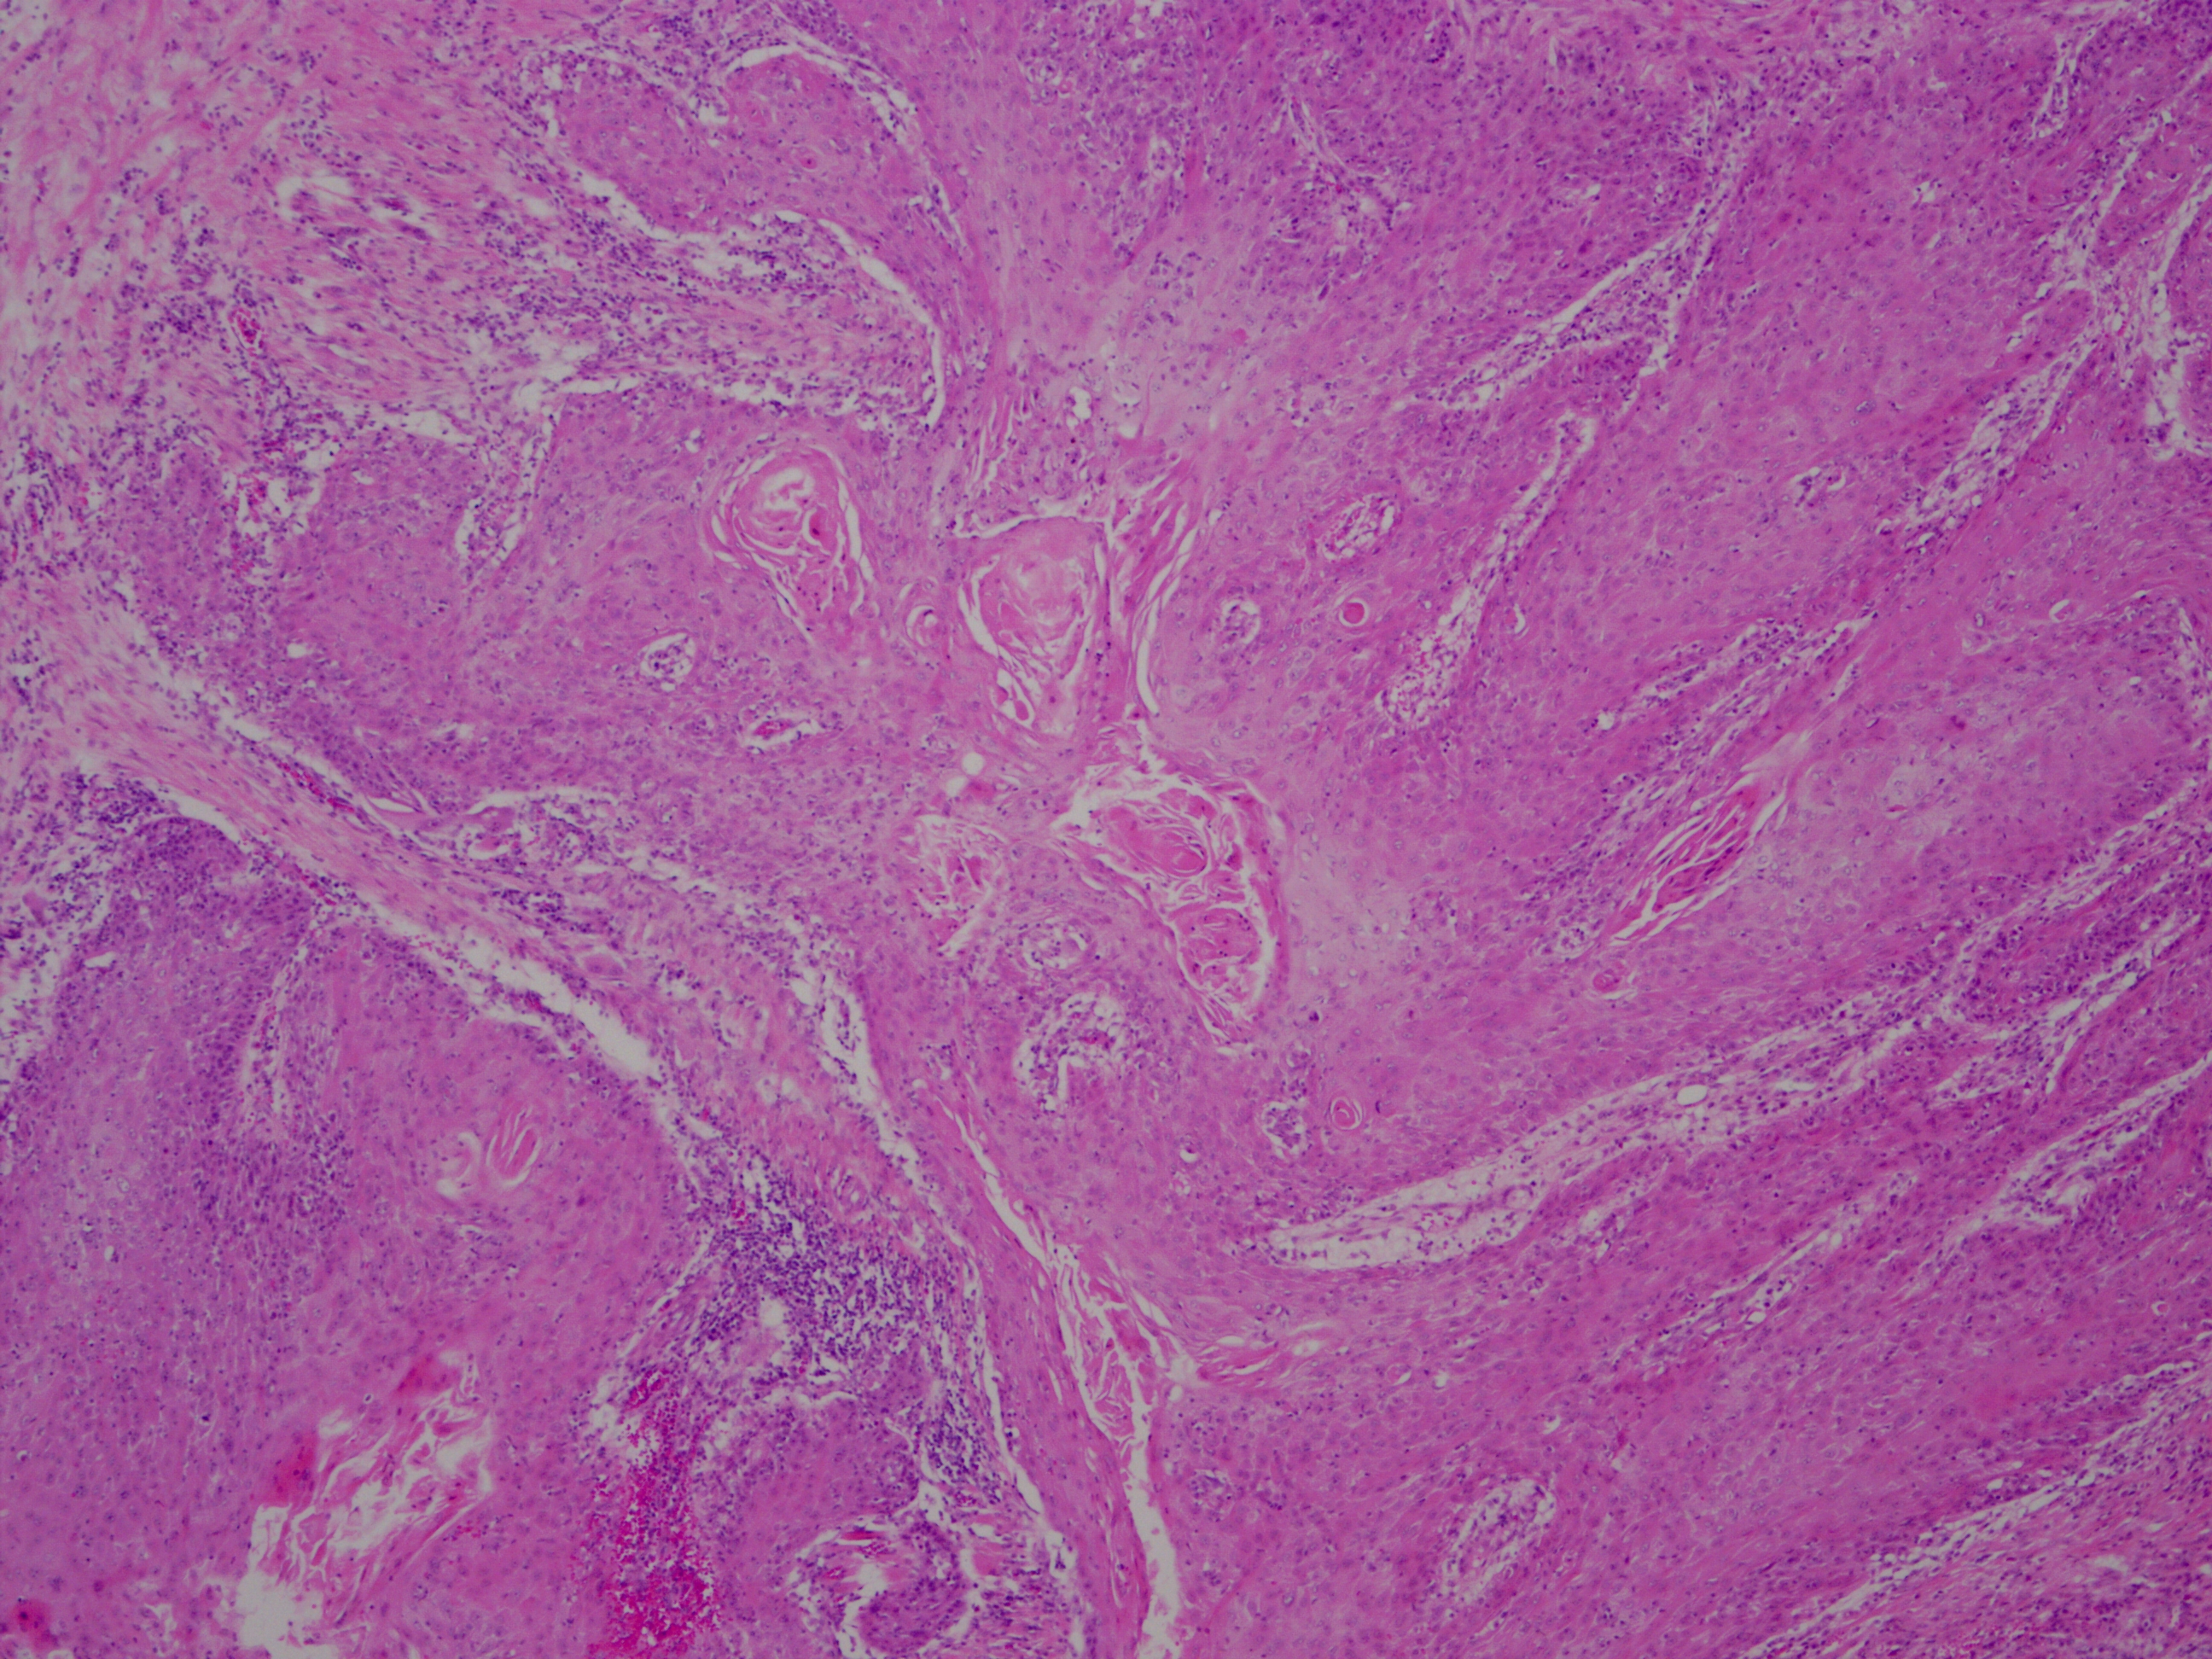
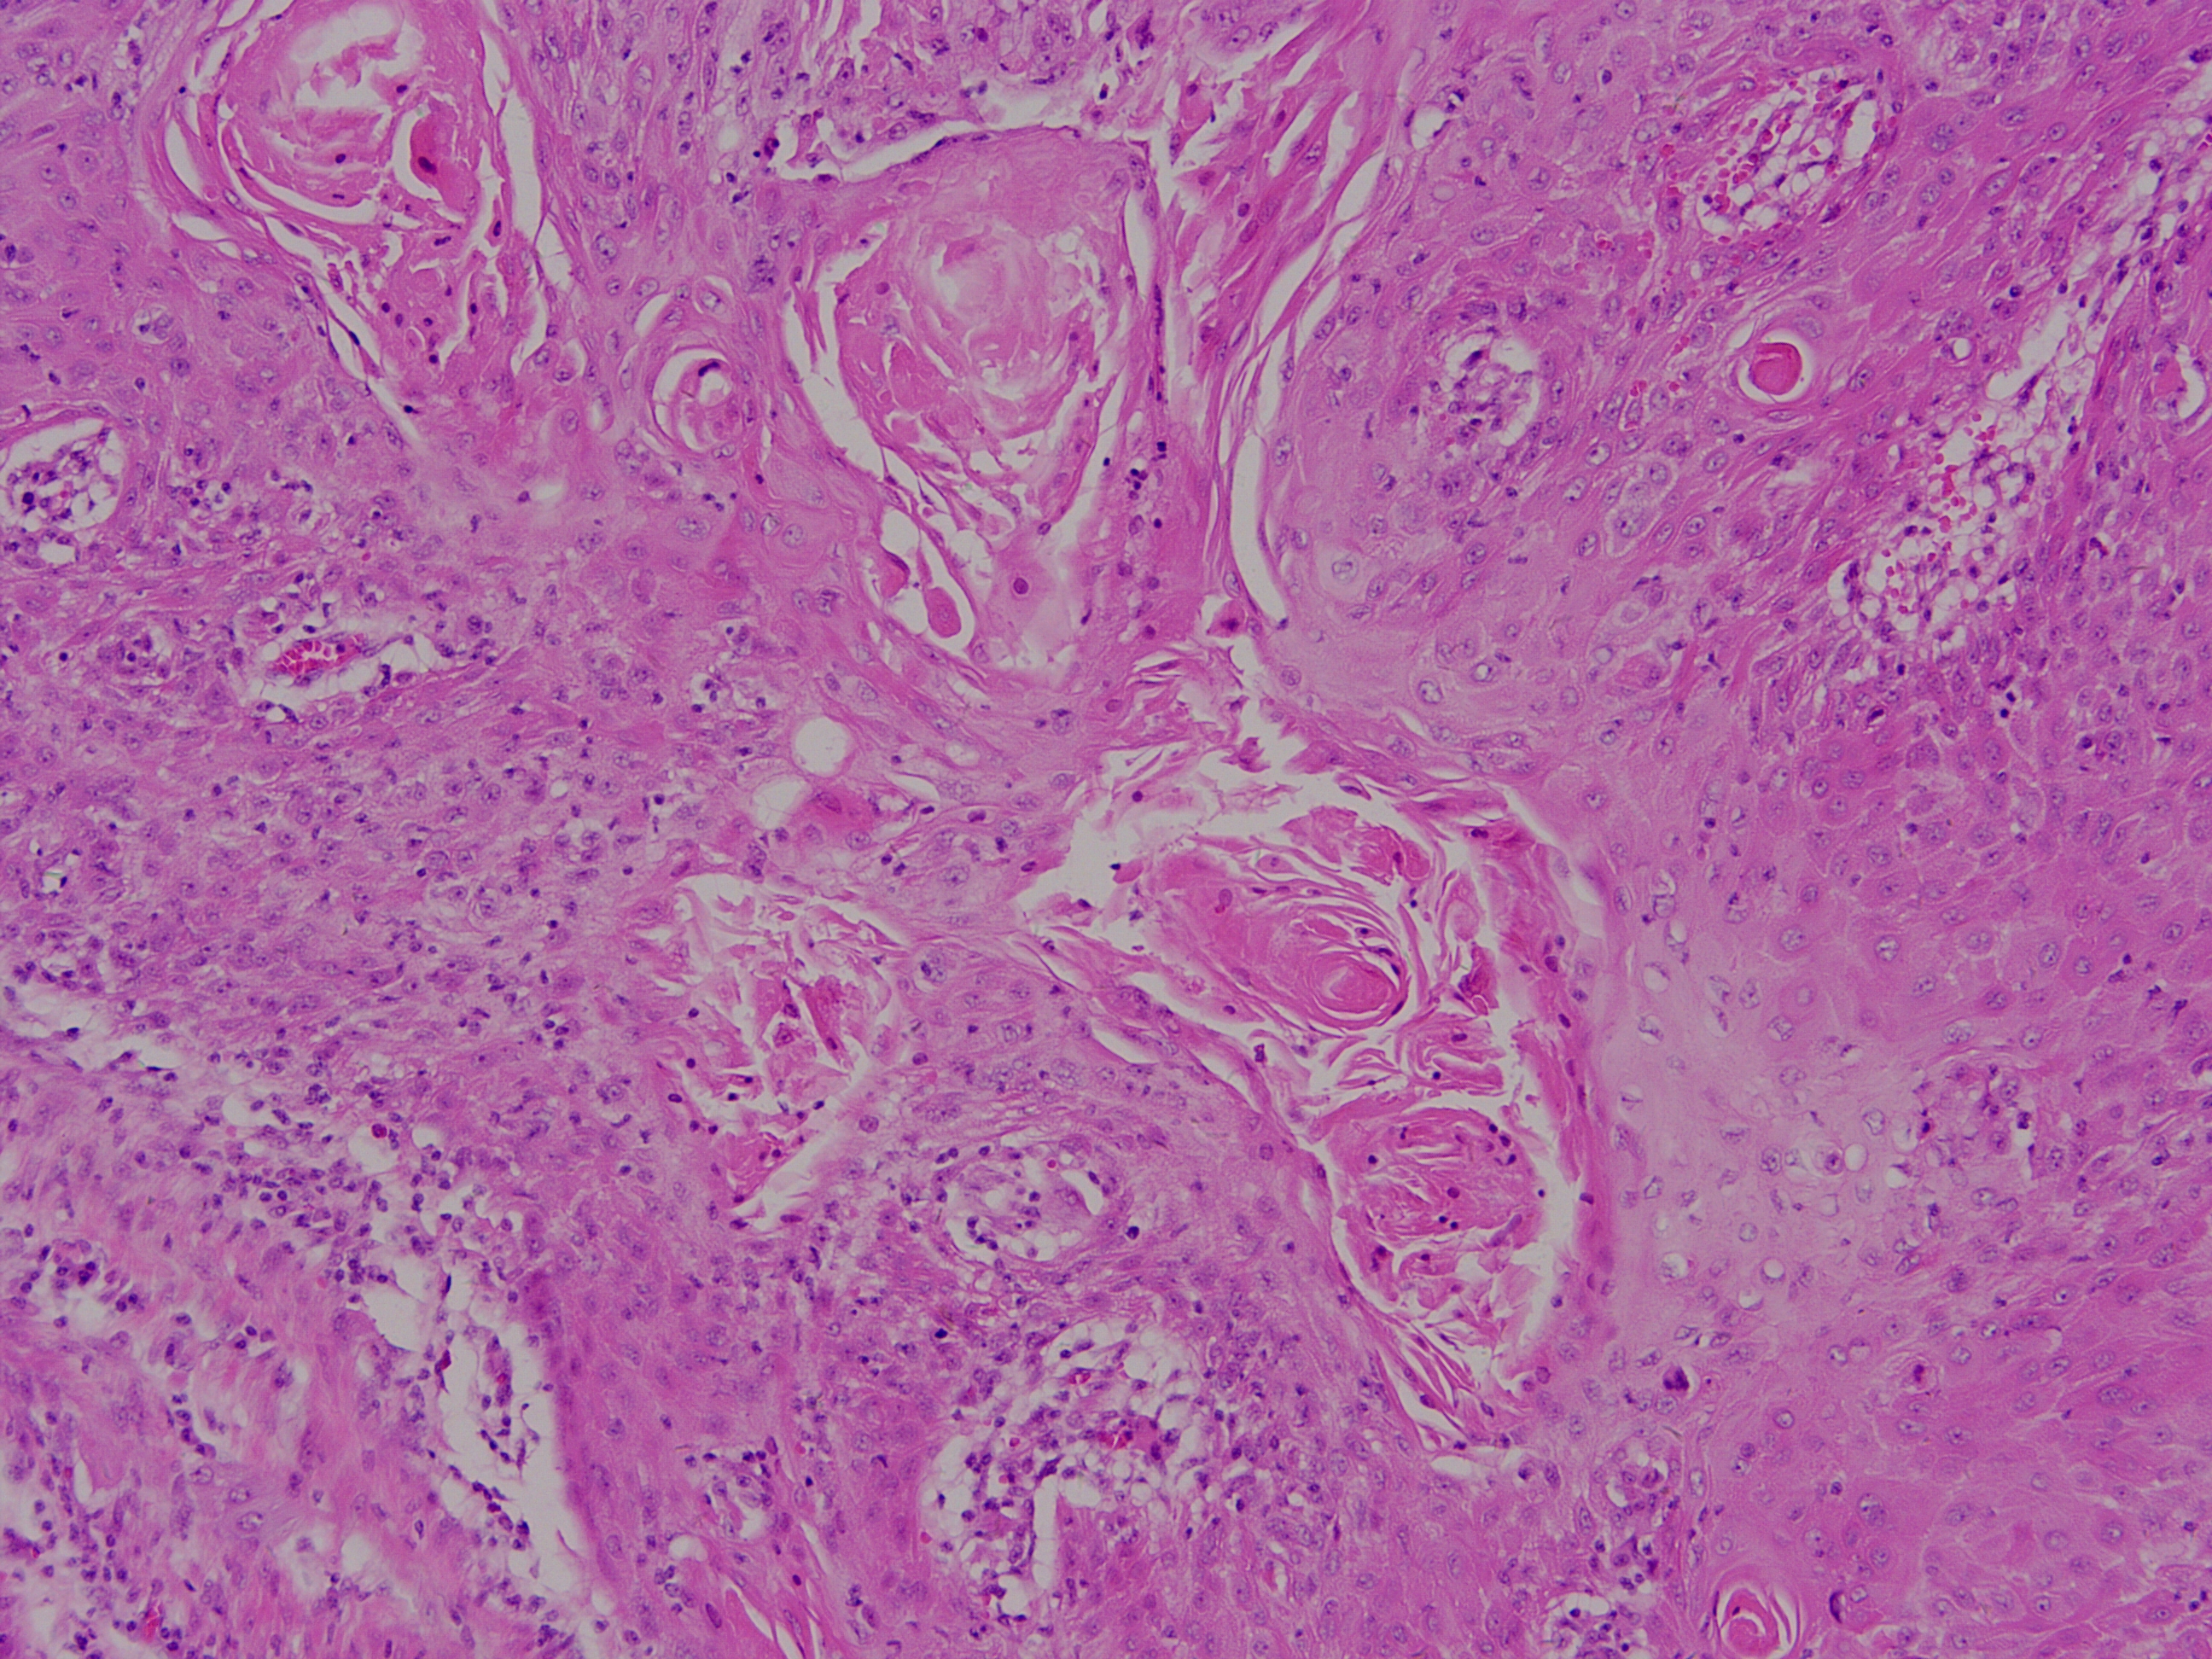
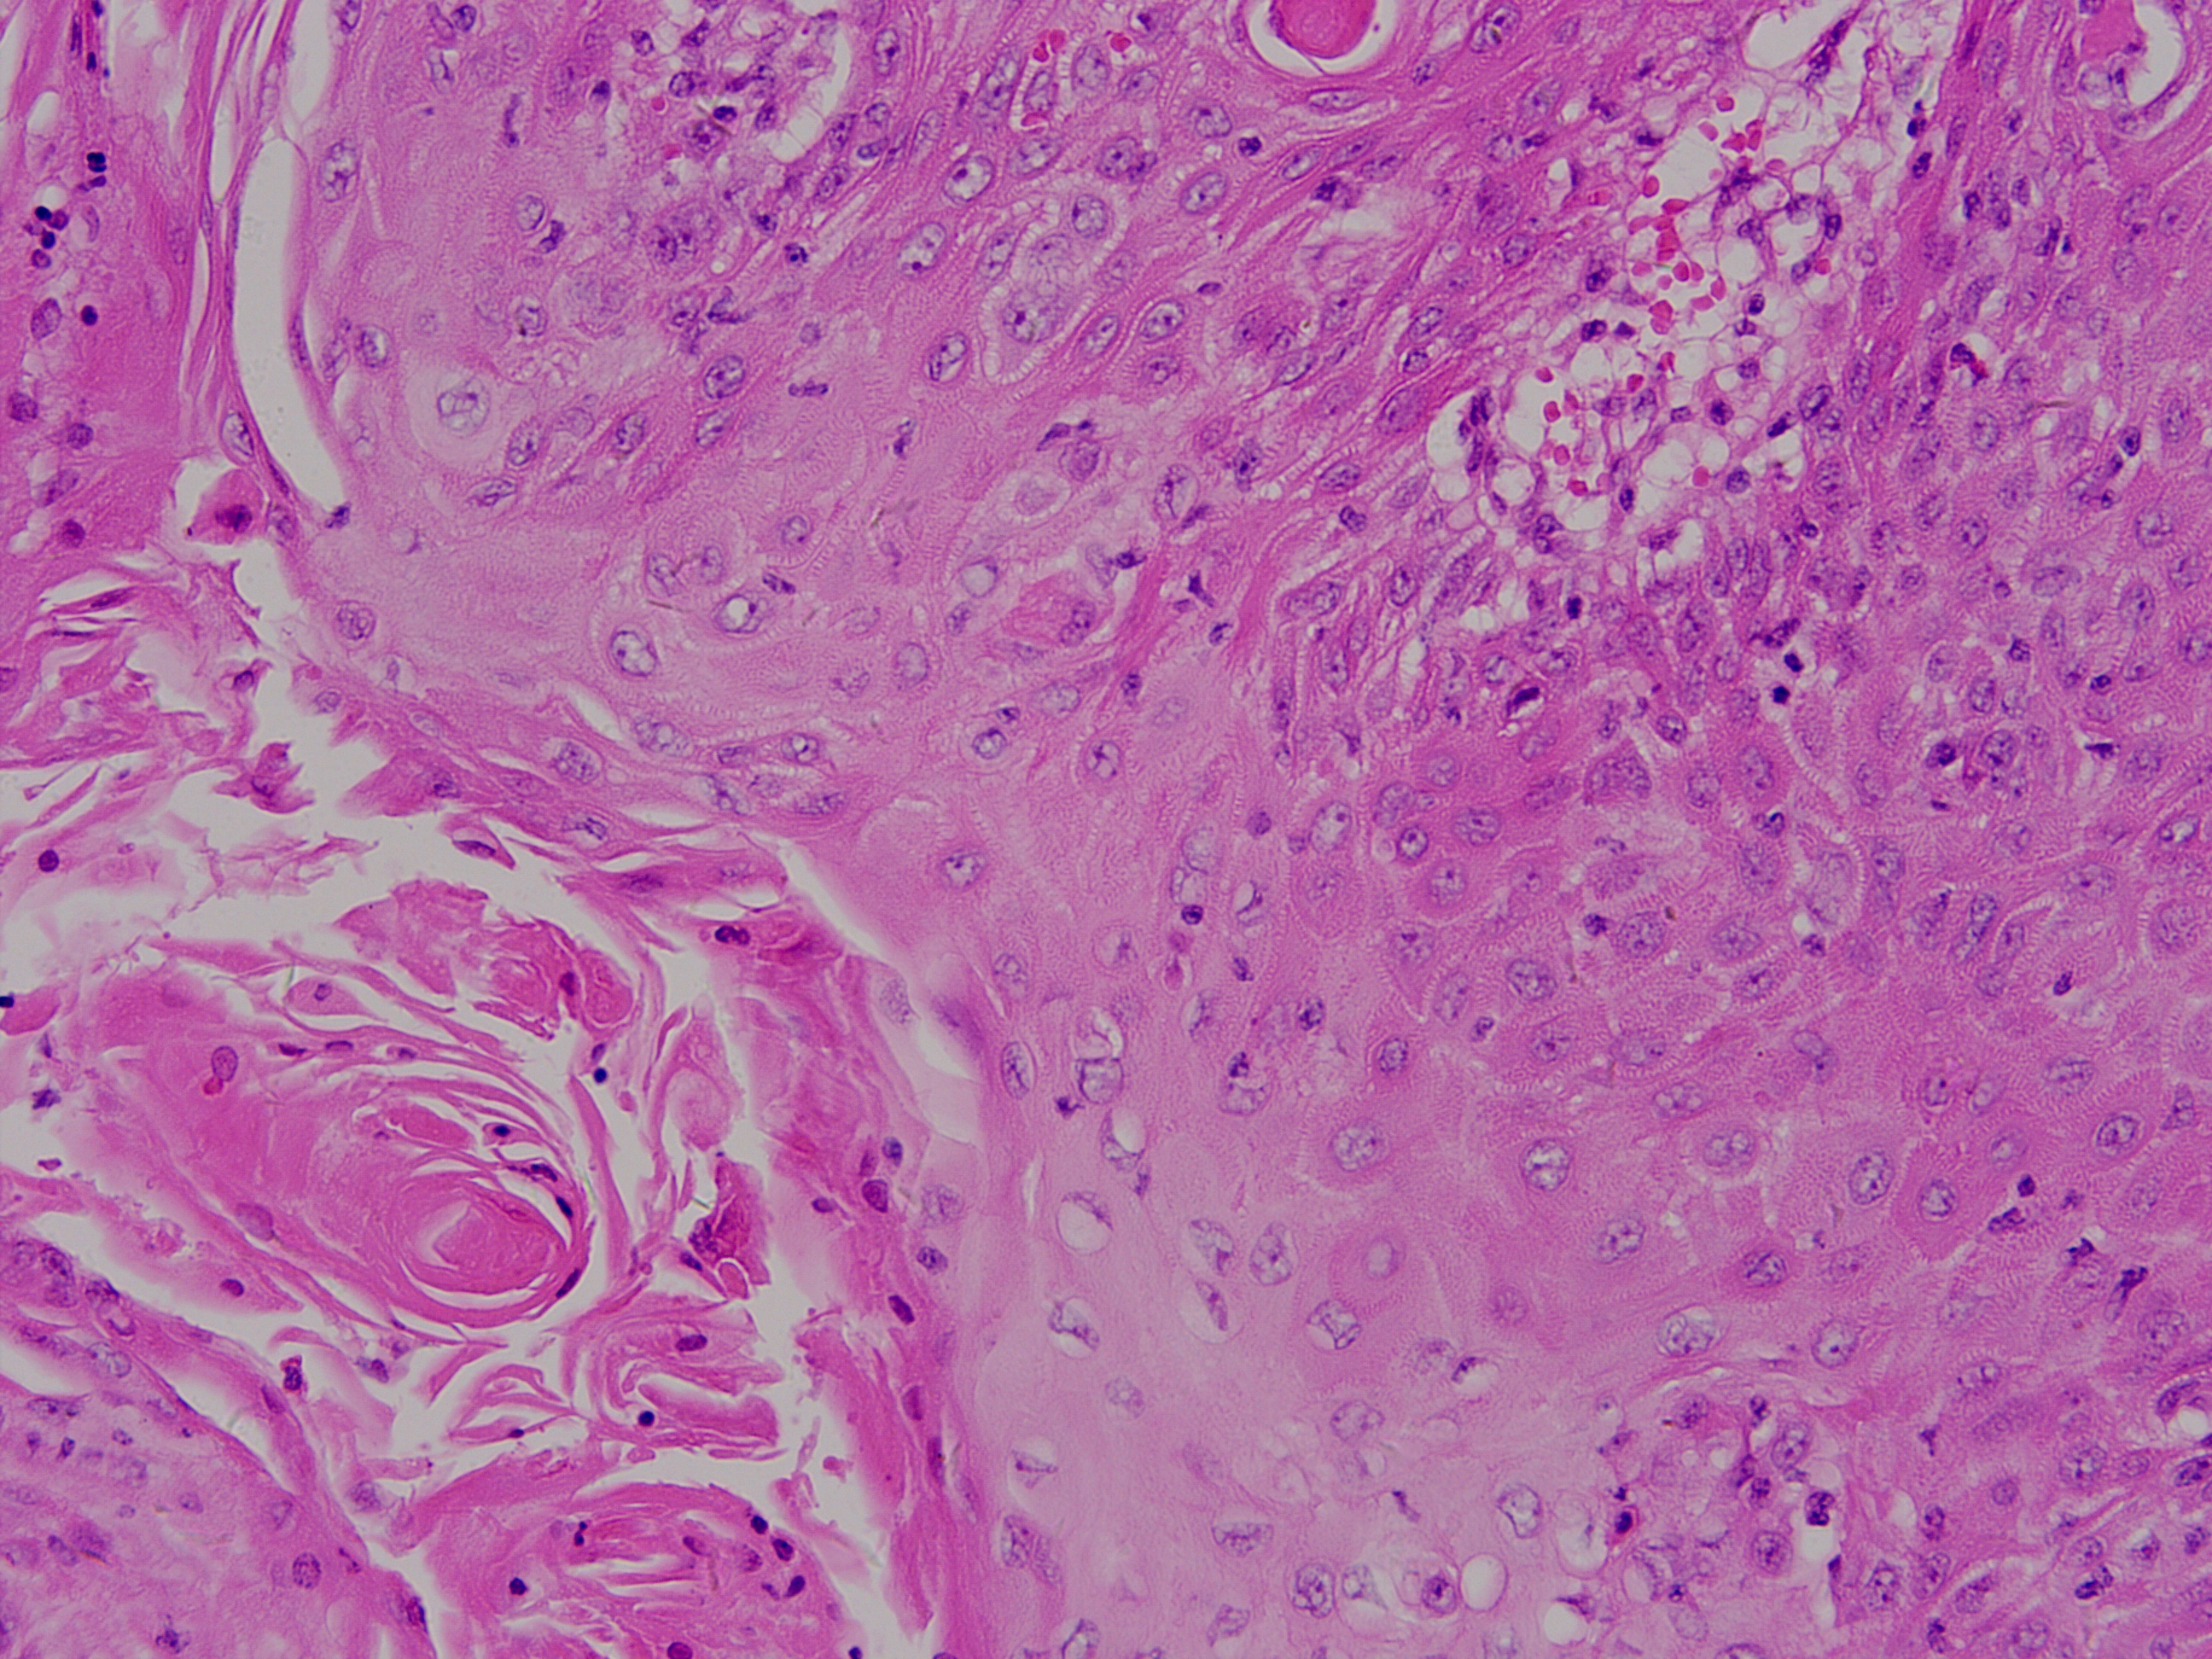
Paraffin section from the inner cheek, H&E: three views of one area from the core of the tumor at ×40, ×100 and ×200, in that order.
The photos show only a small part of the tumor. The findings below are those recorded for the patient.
The tumor was diagnosed as oral squamous cell carcinoma, well differentiated. The record also documents lymph node metastasis. The record shows no perineural invasion (PNI) or intravascular tumor emboli. The record gives the resection margin as clear of tumor.